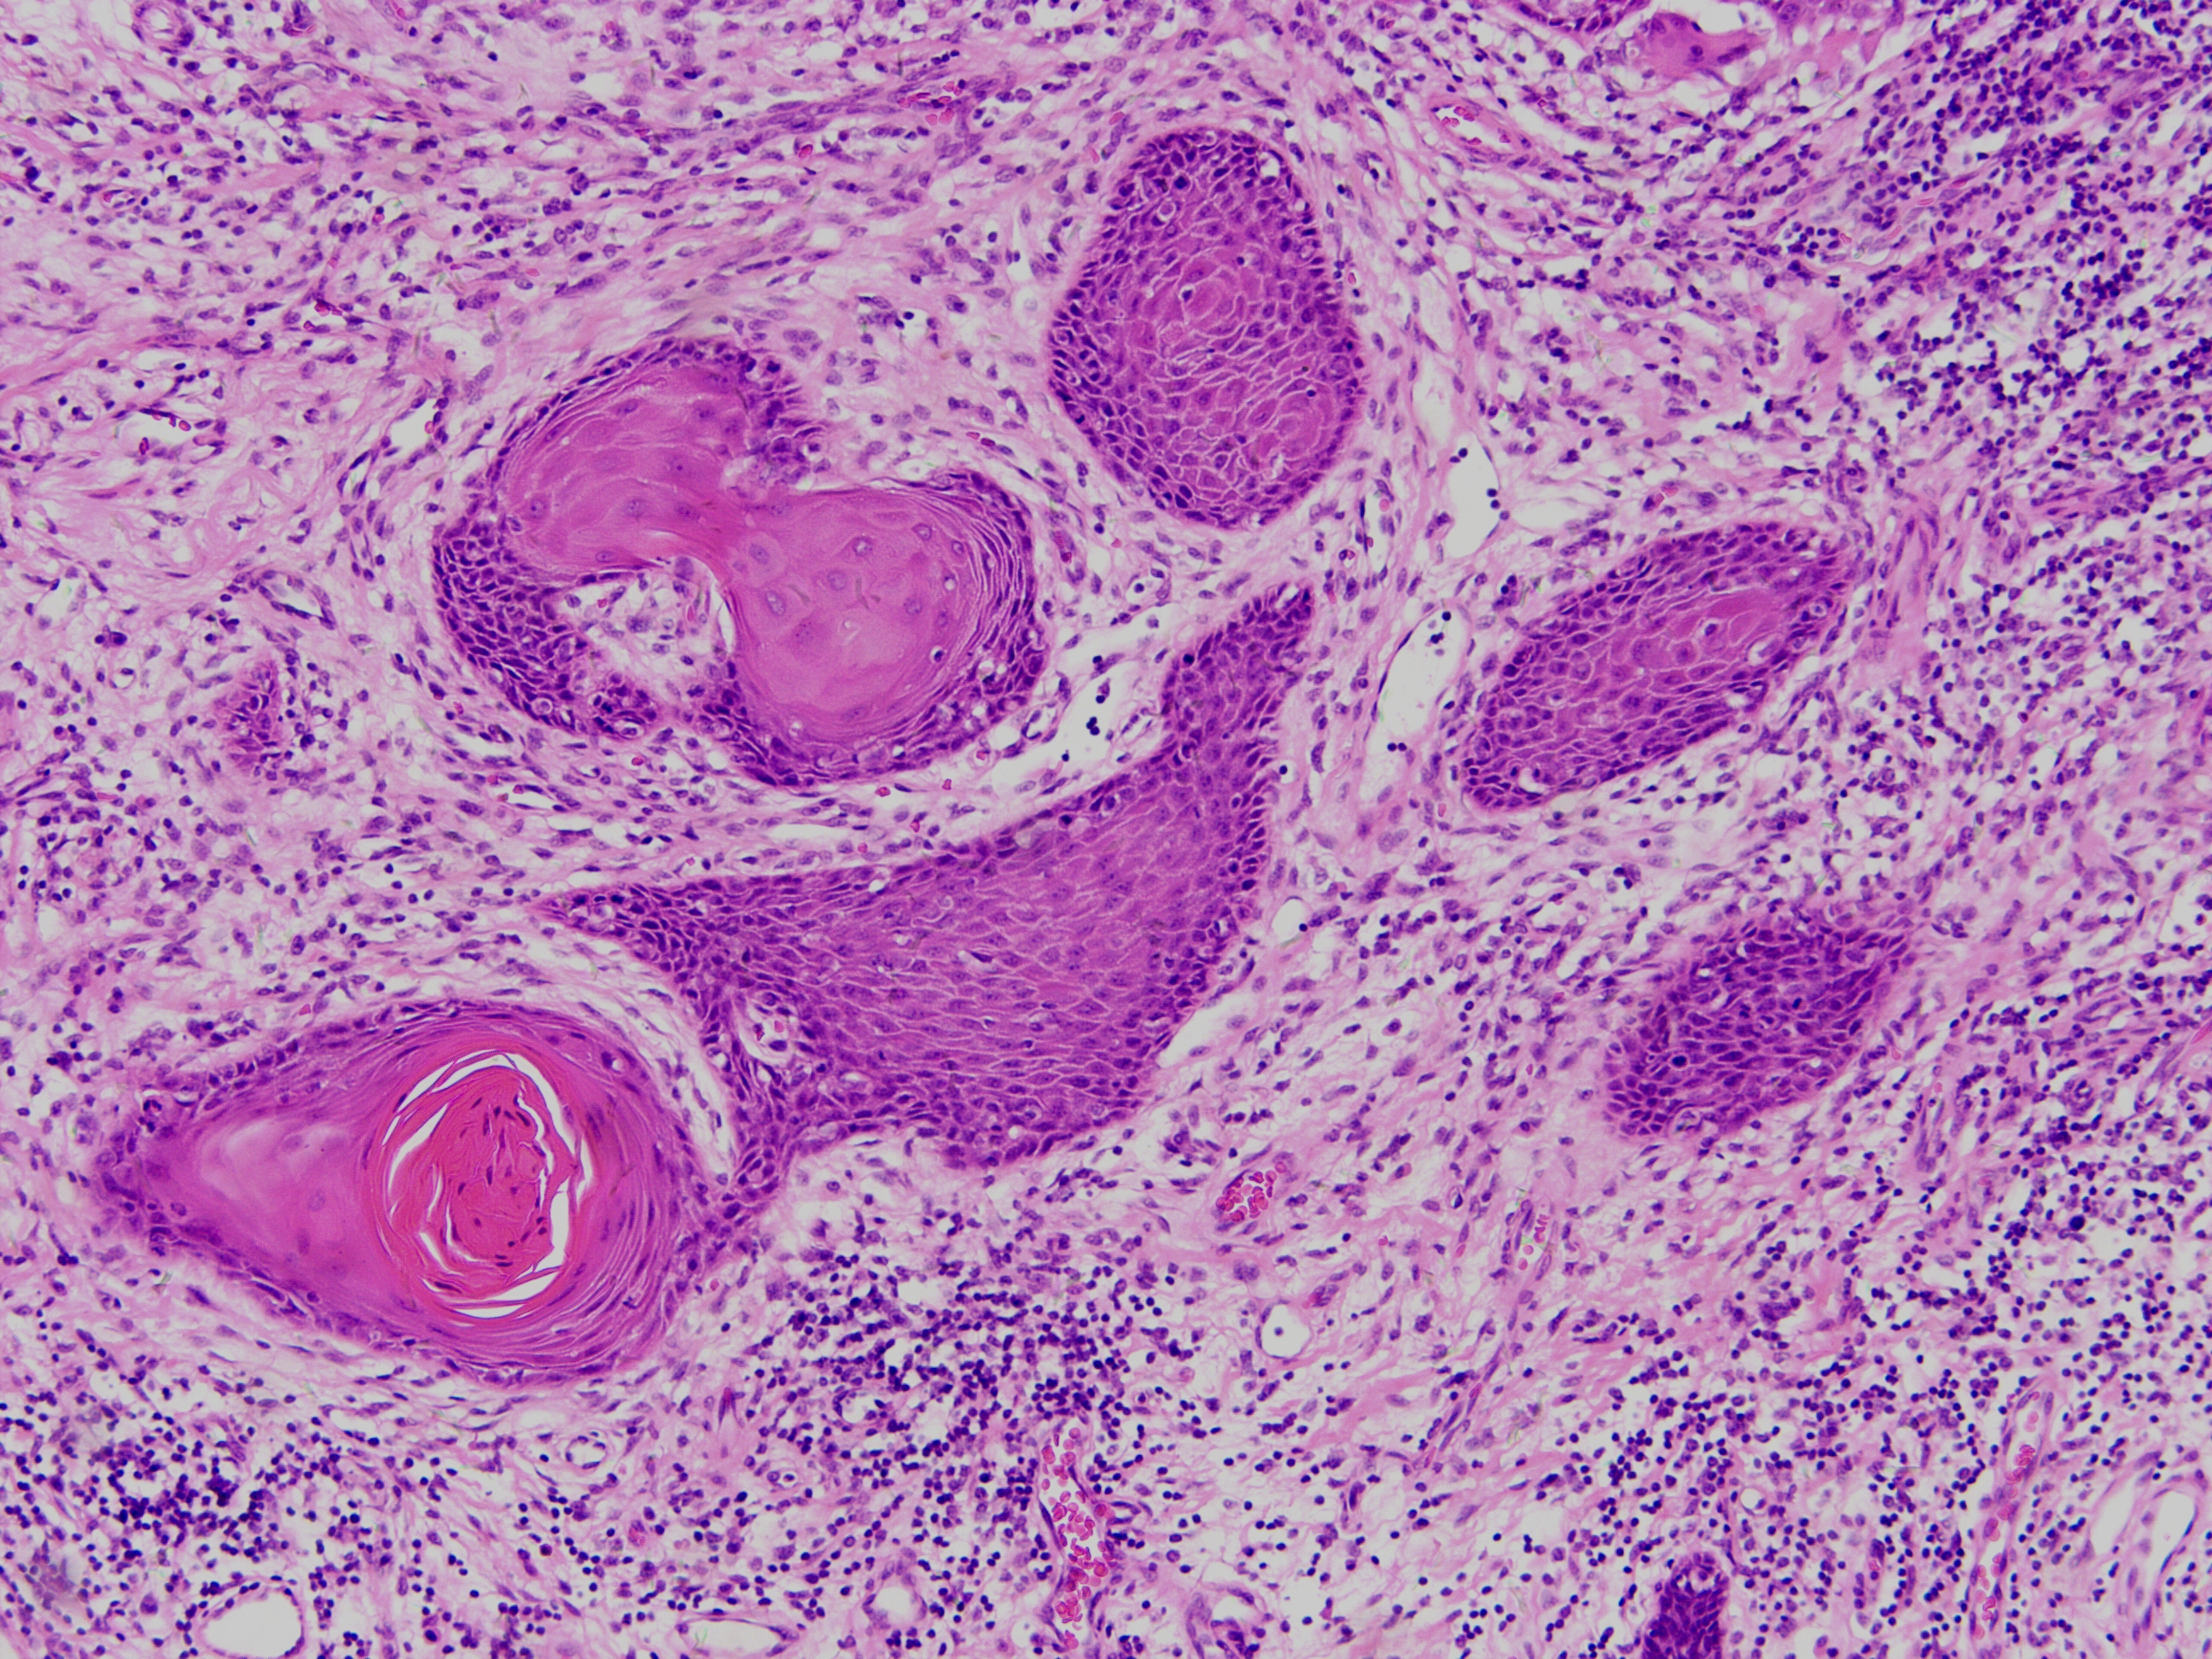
View 1: ×100.
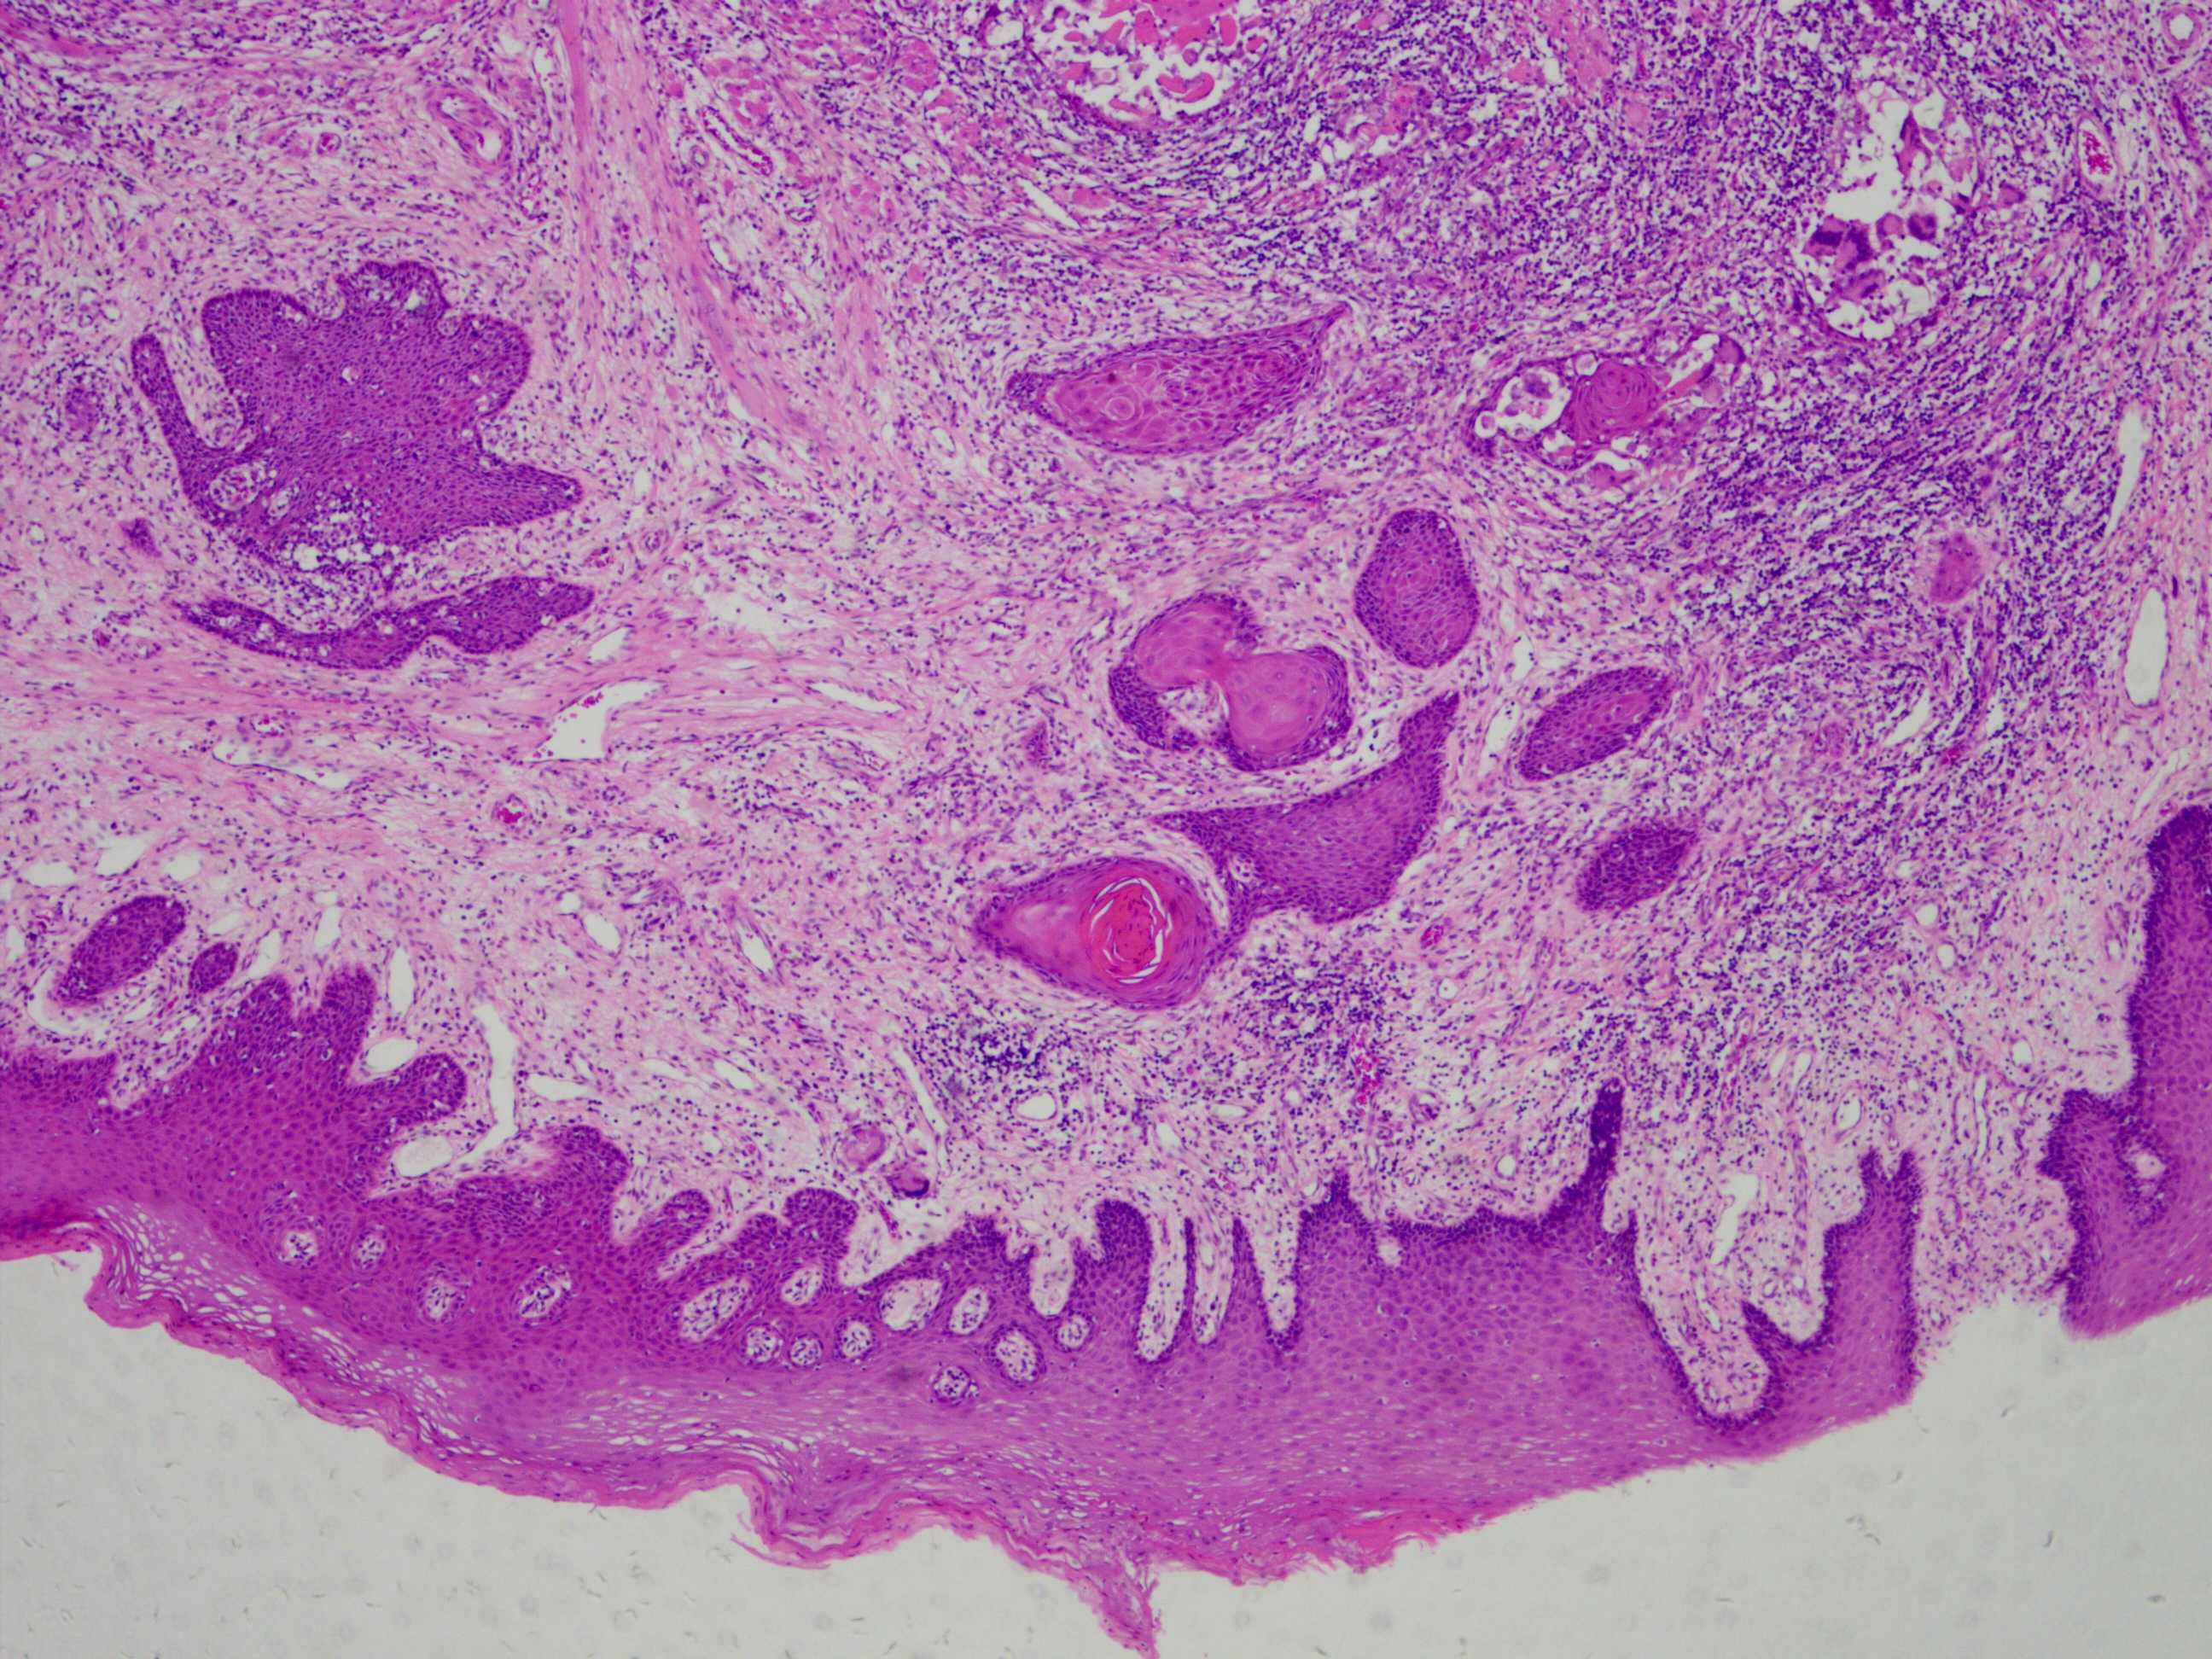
View 2: ×40.
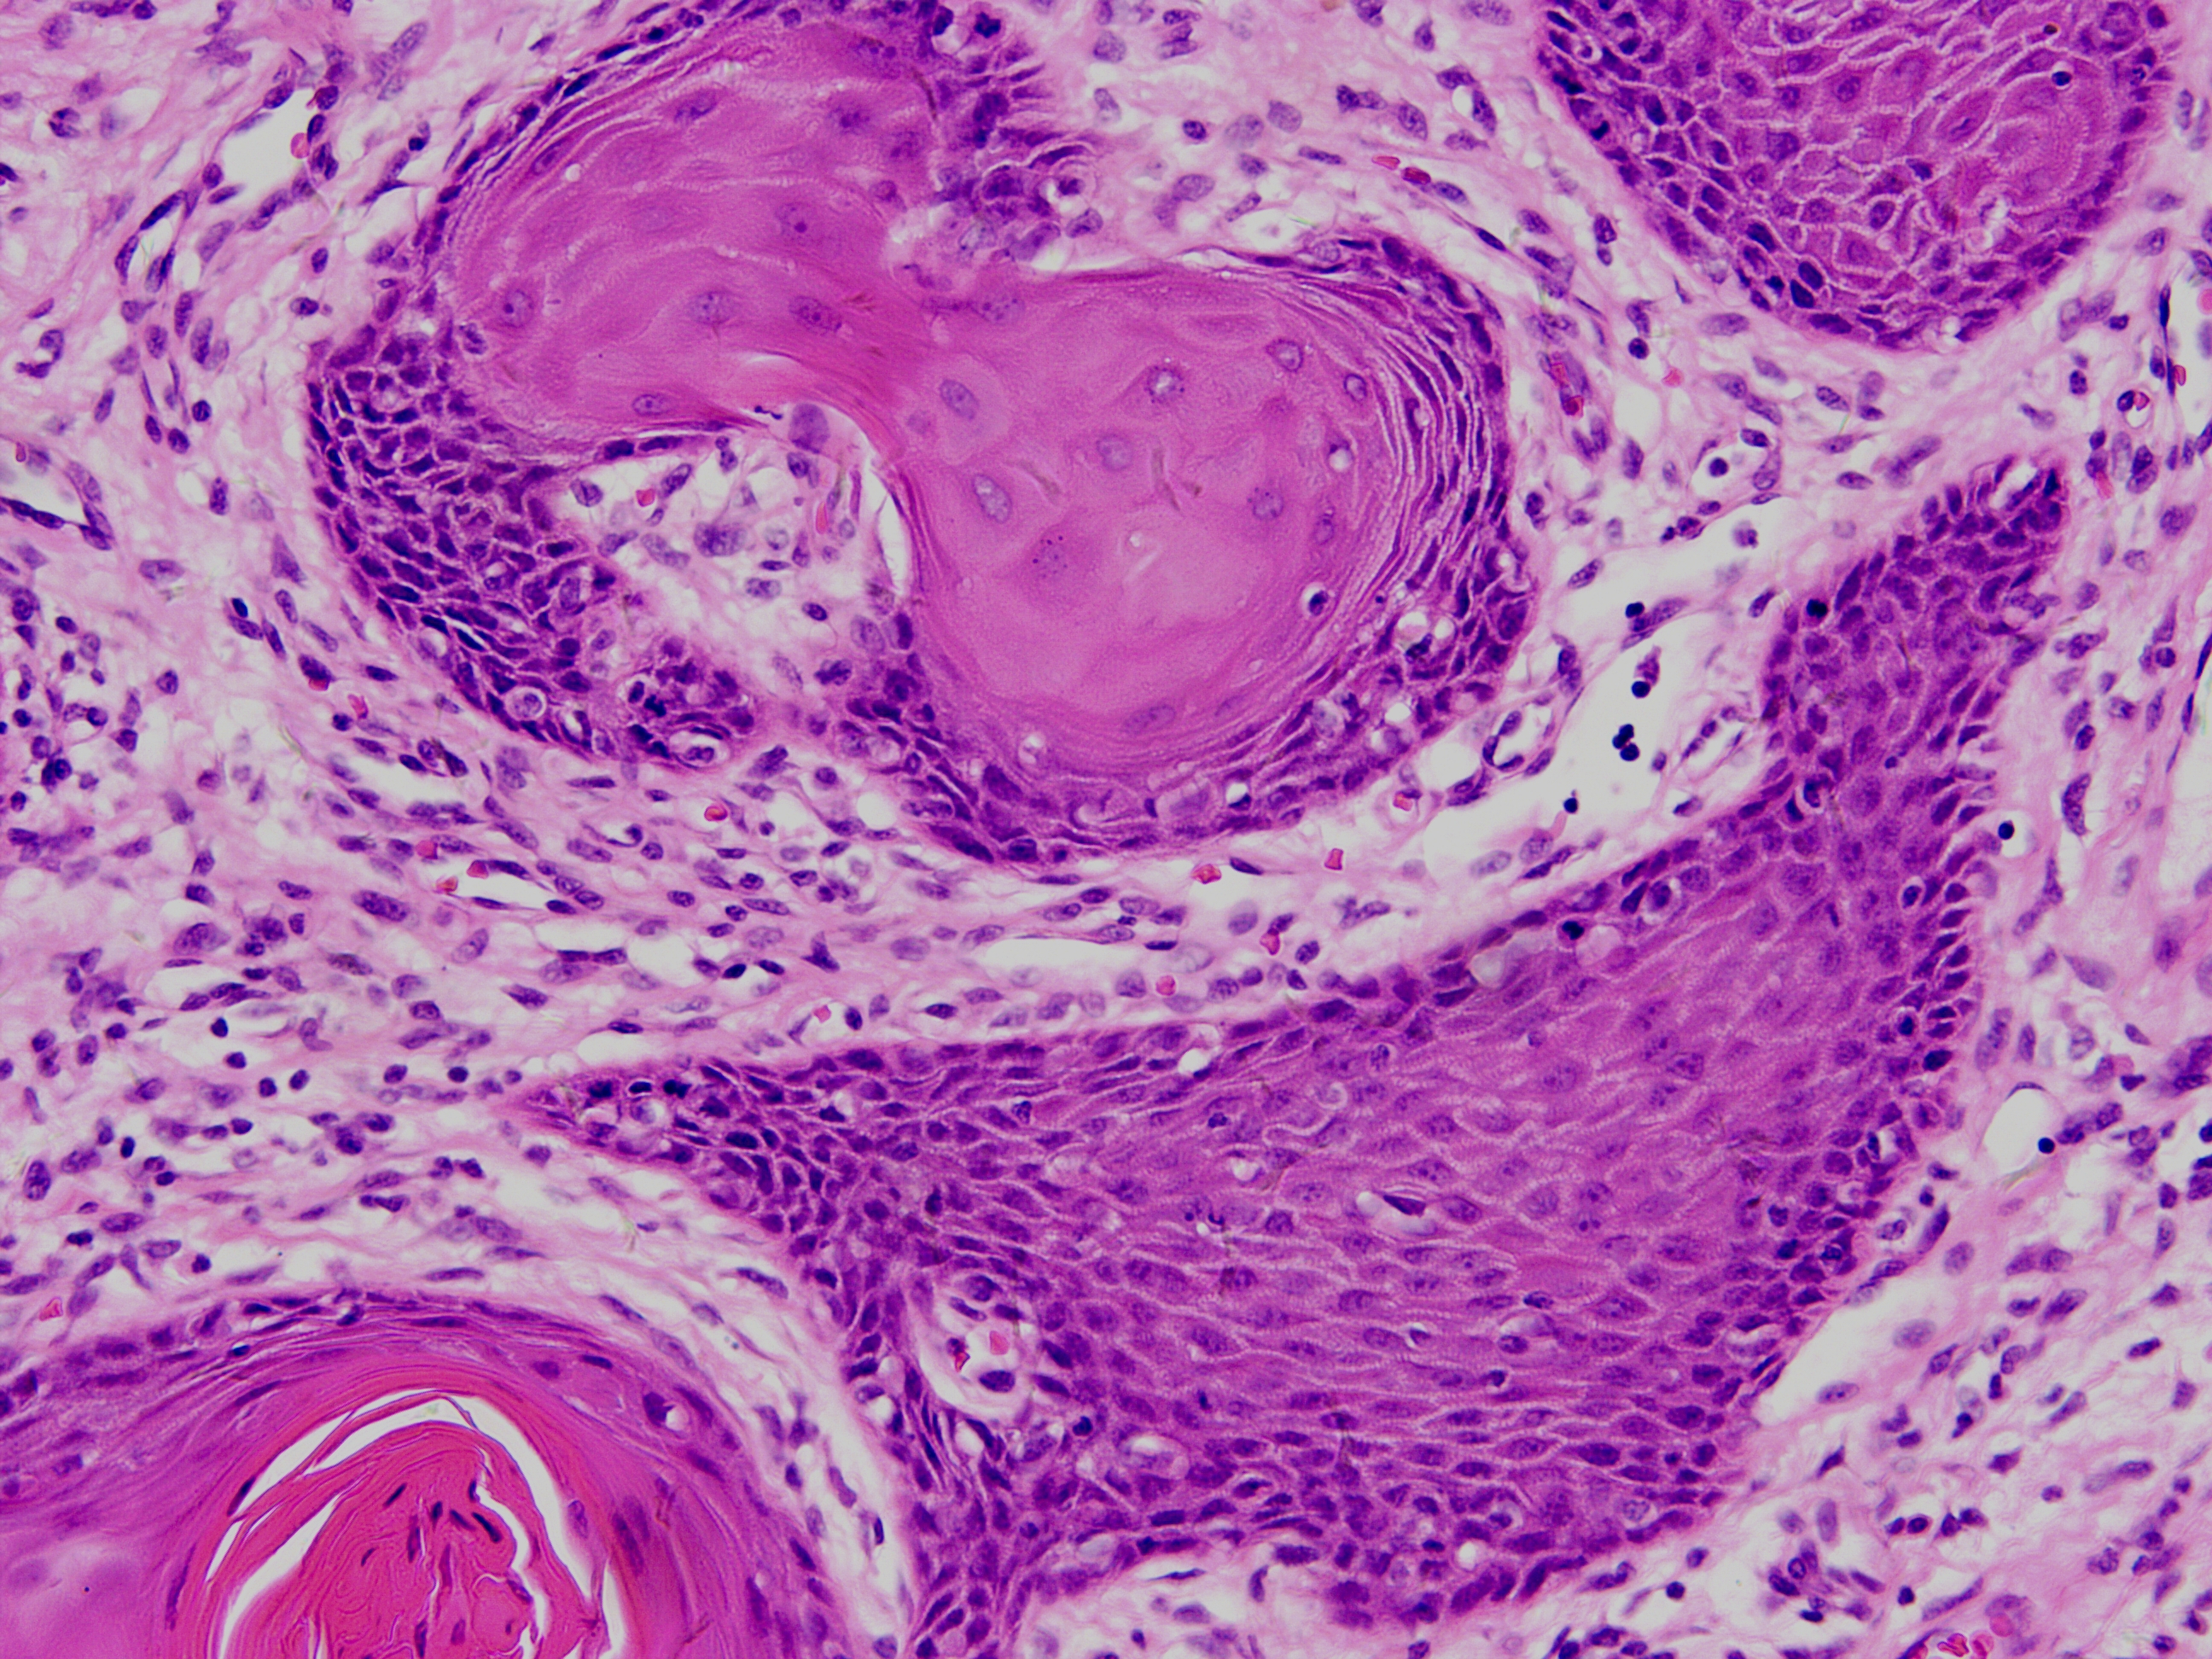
View 3: ×200.
Hematoxylin and eosin section from the tongue, with the lesion photographed through the microscope.
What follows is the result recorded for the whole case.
The tumor was diagnosed as squamous cell carcinoma (SCC), well differentiated.